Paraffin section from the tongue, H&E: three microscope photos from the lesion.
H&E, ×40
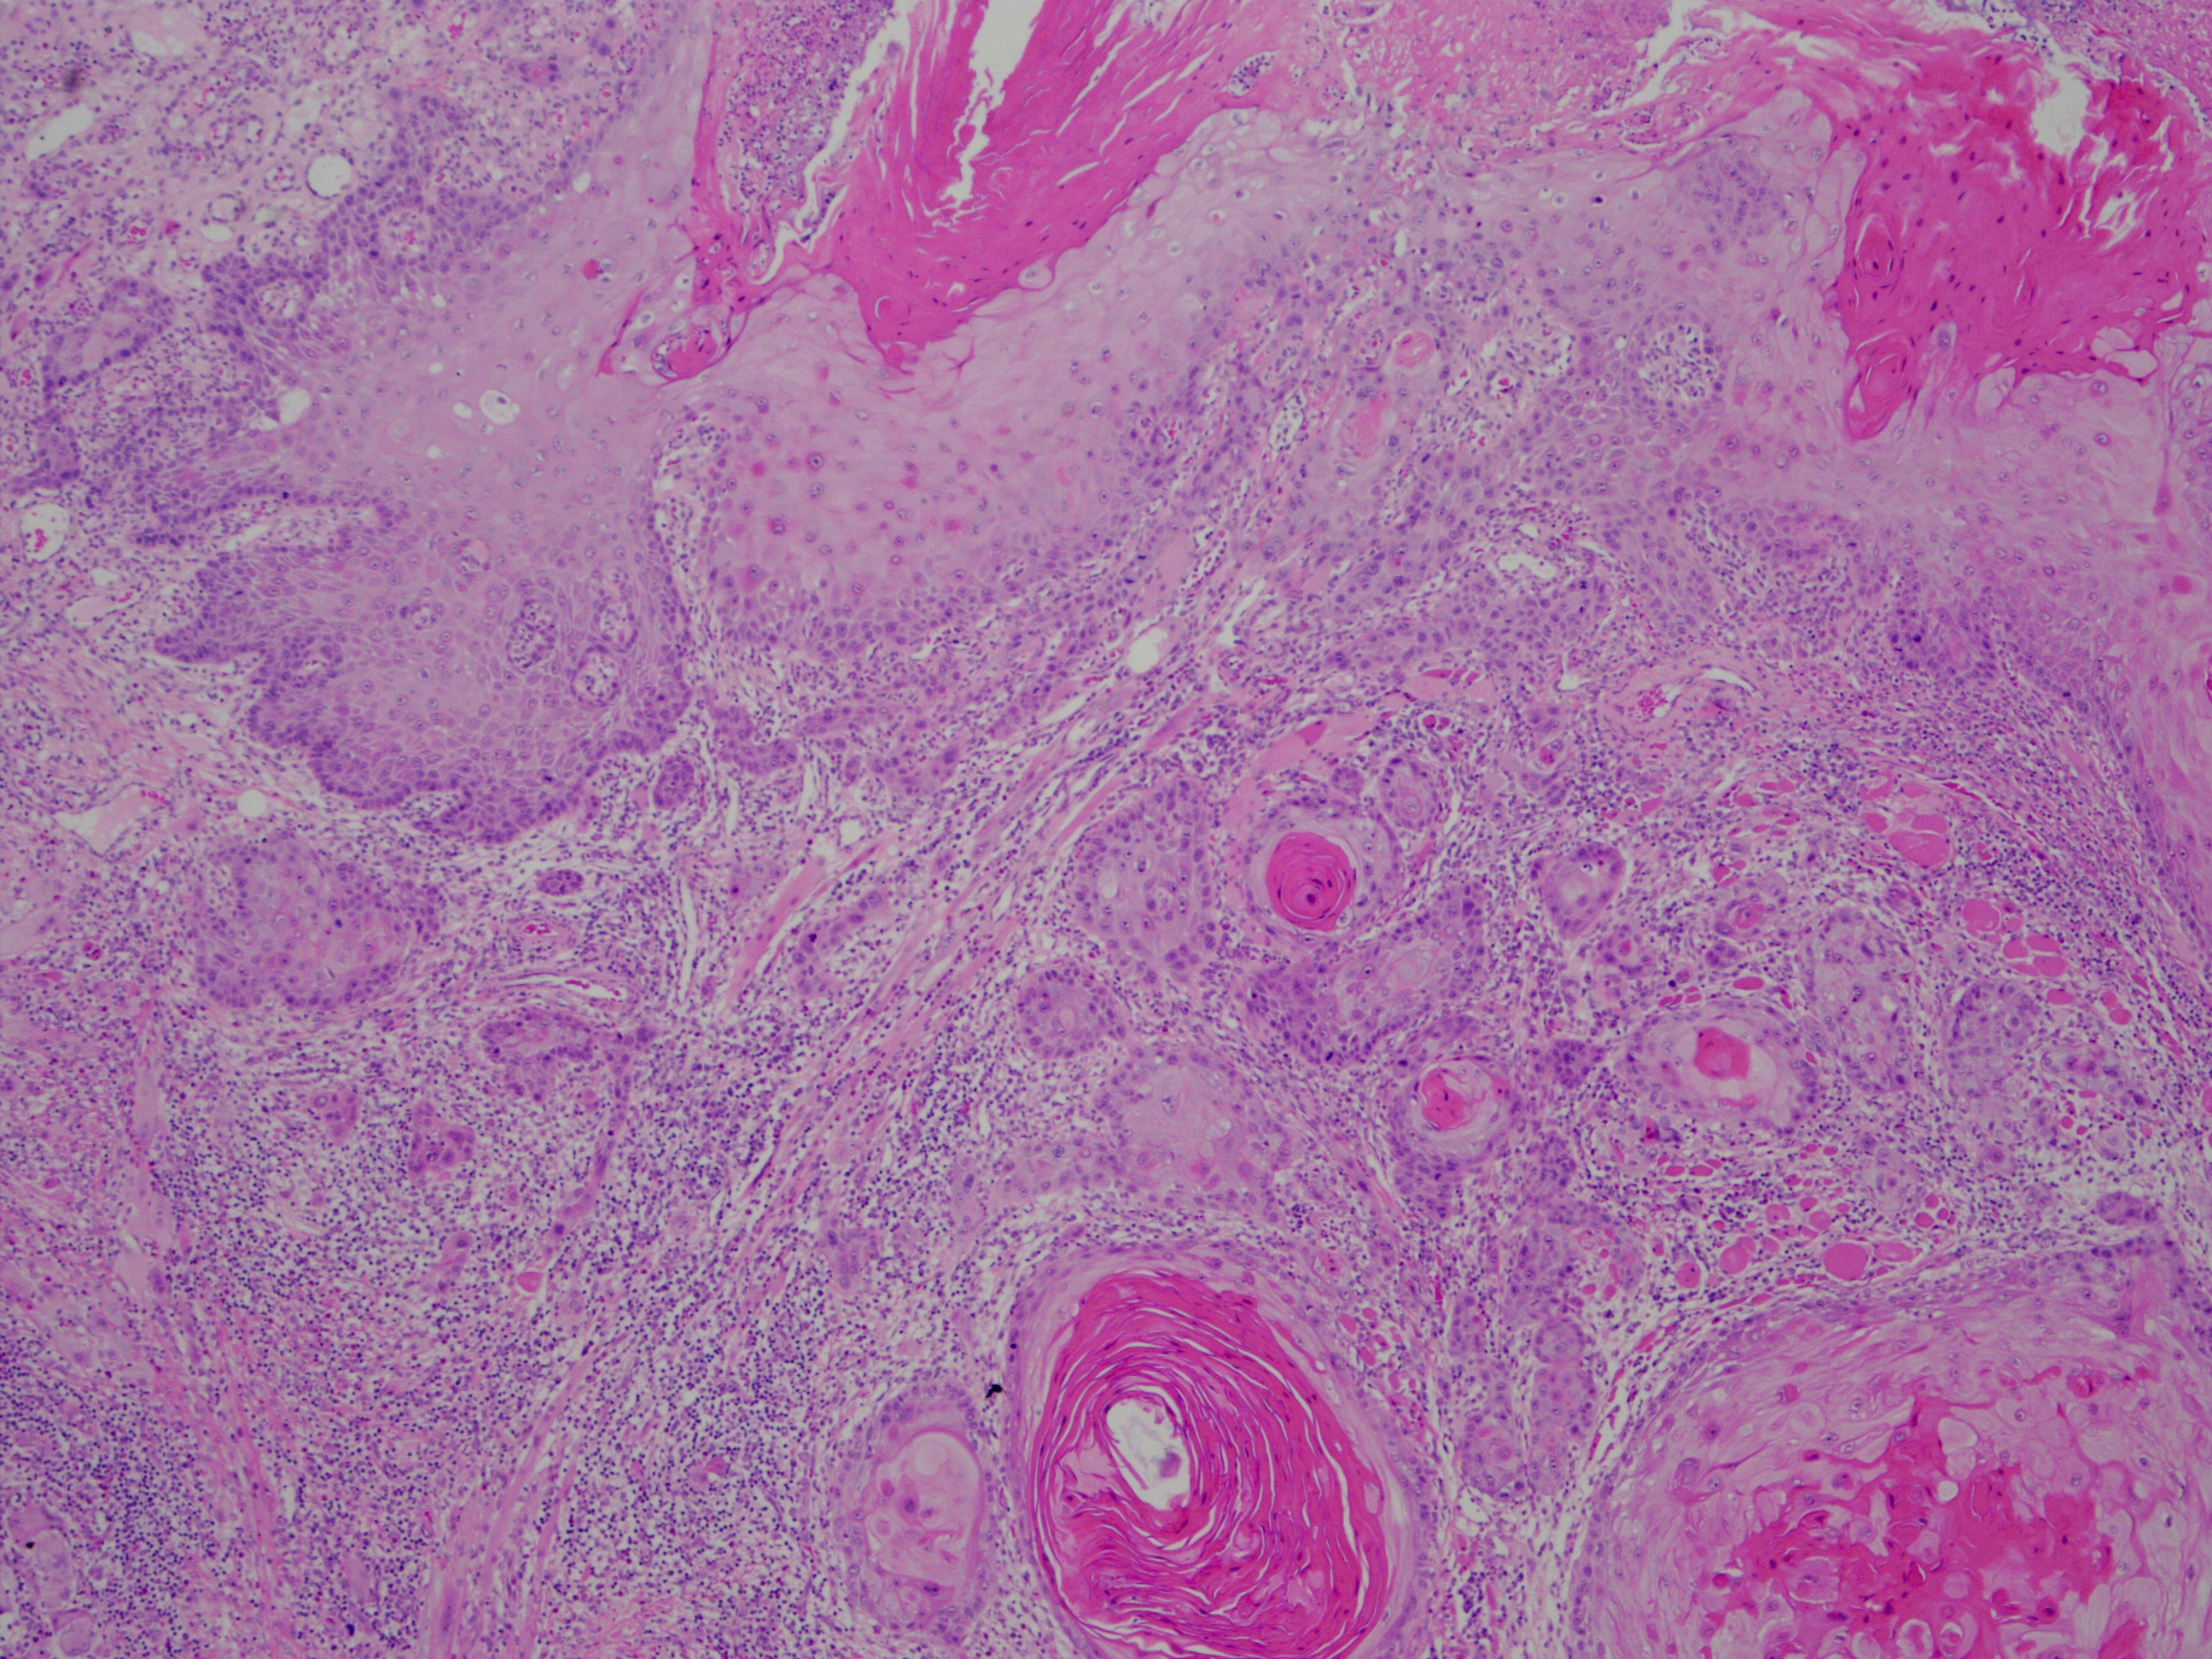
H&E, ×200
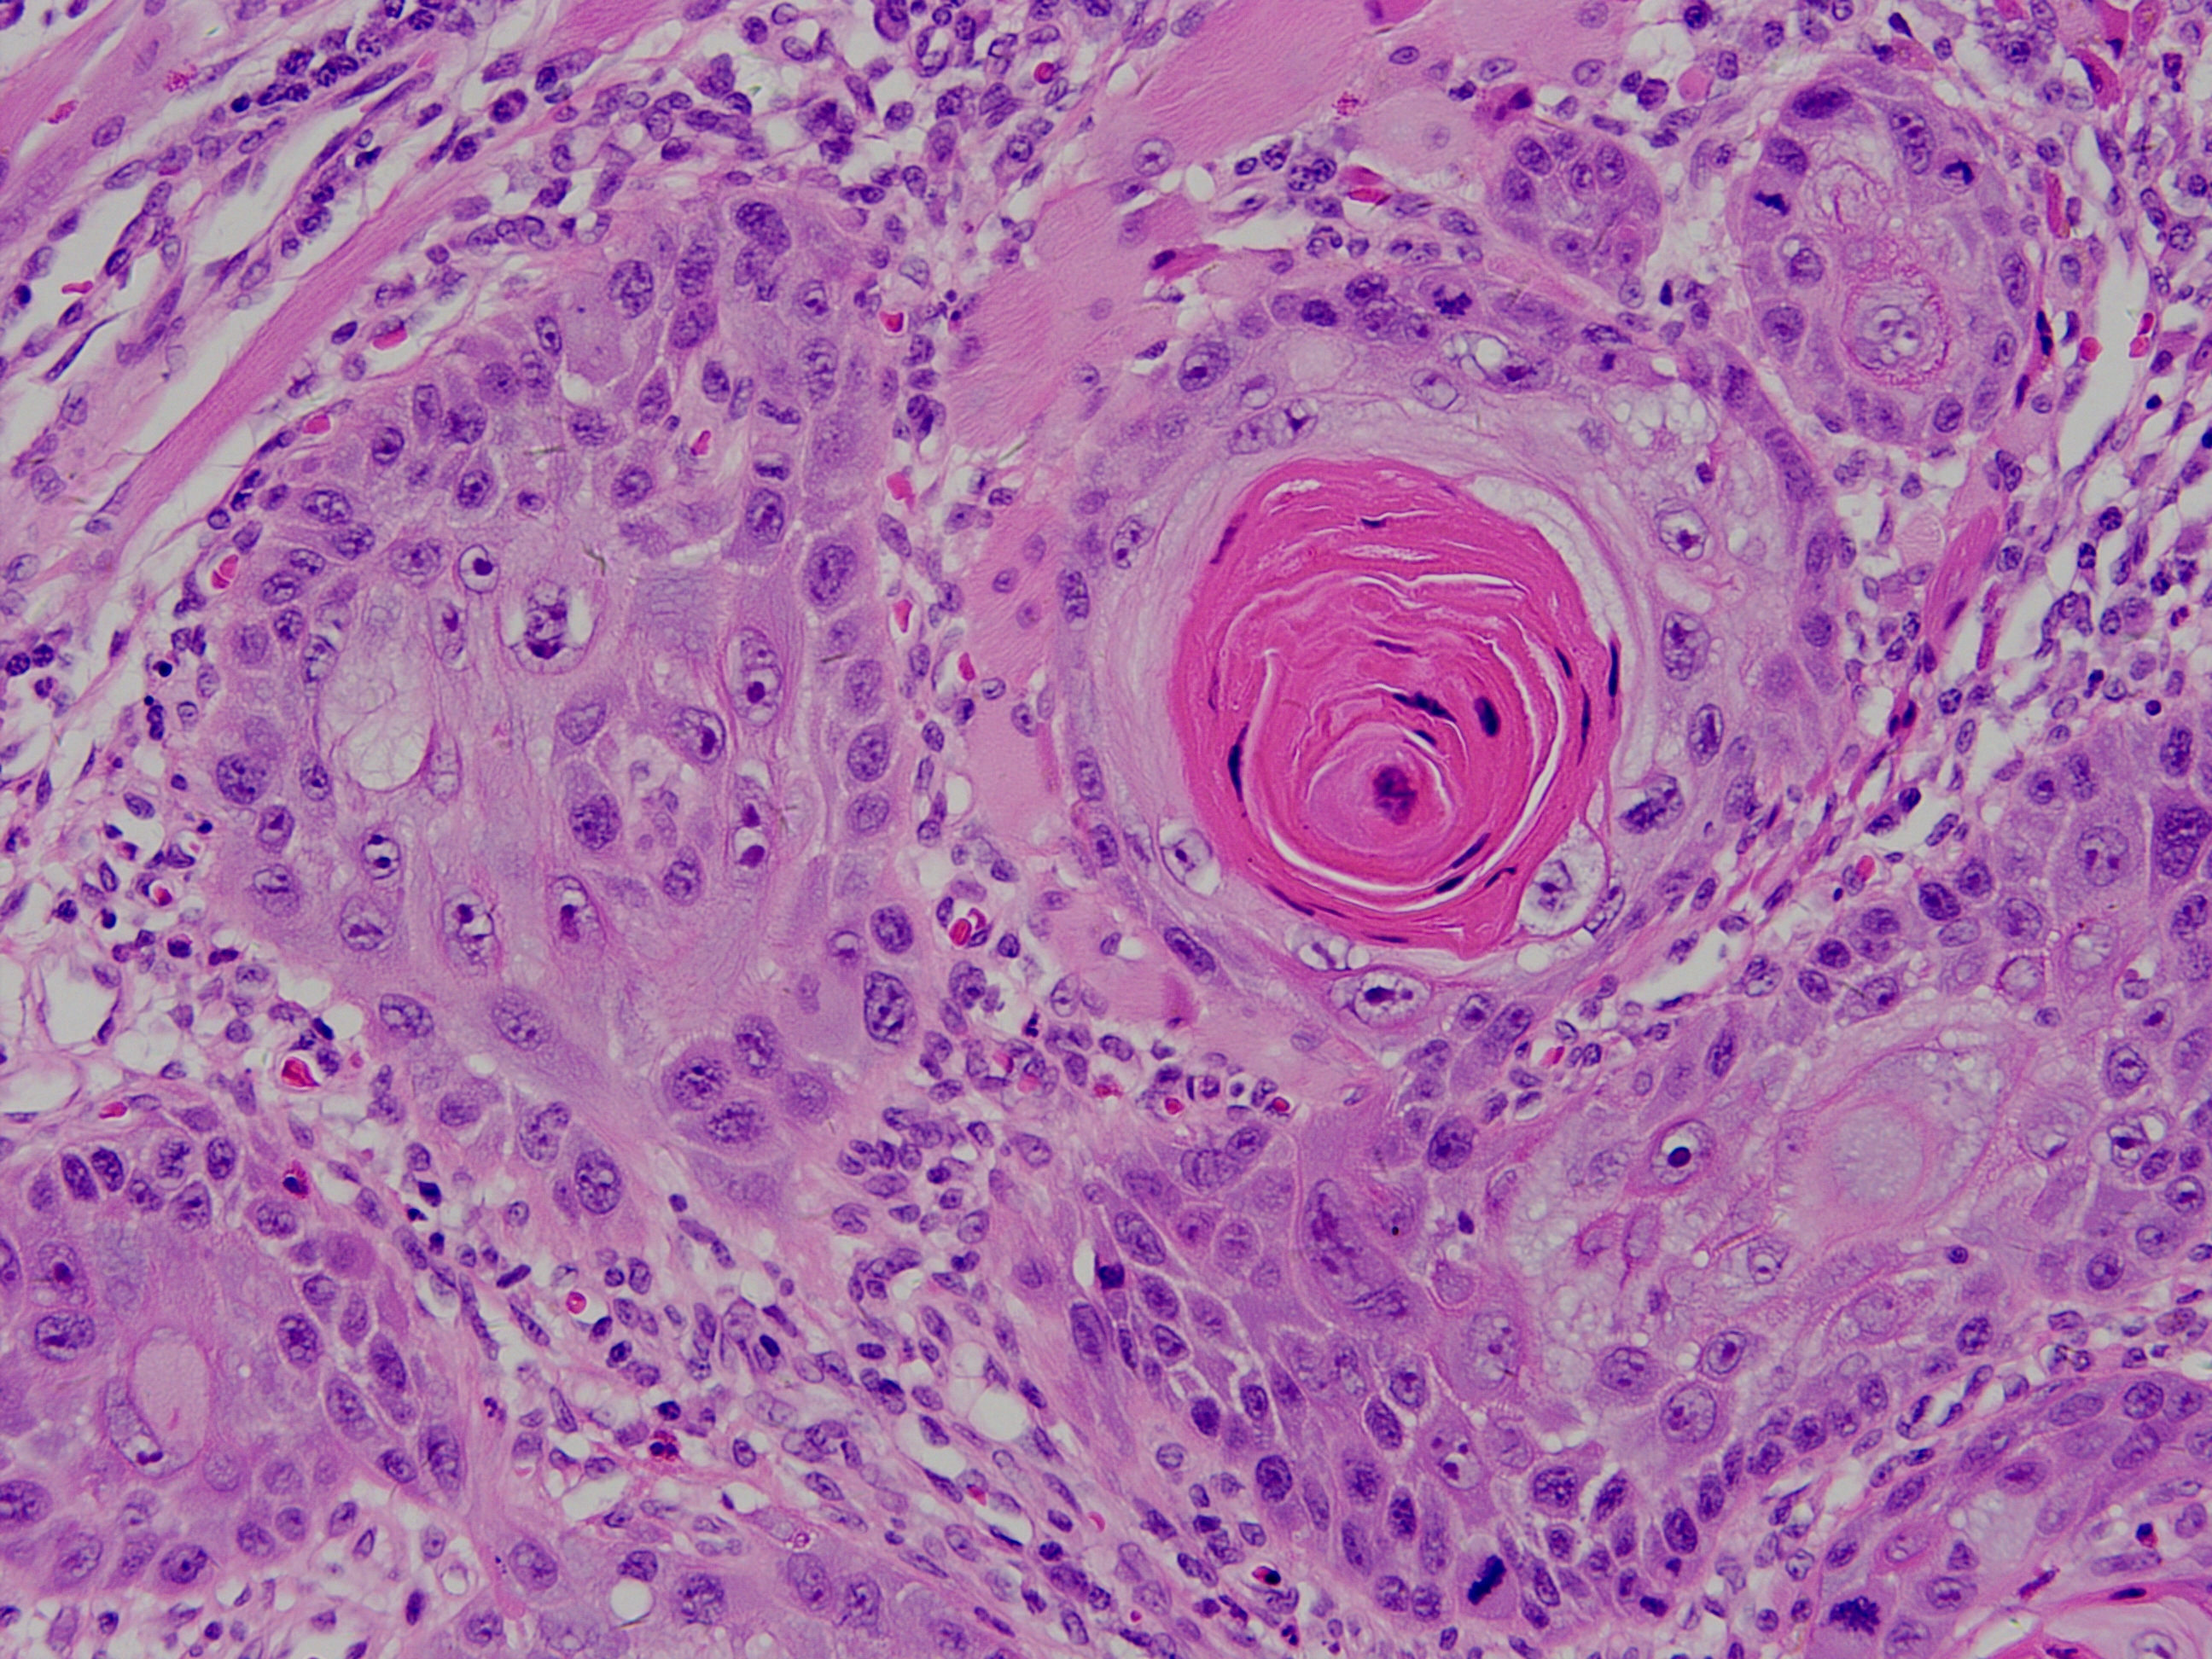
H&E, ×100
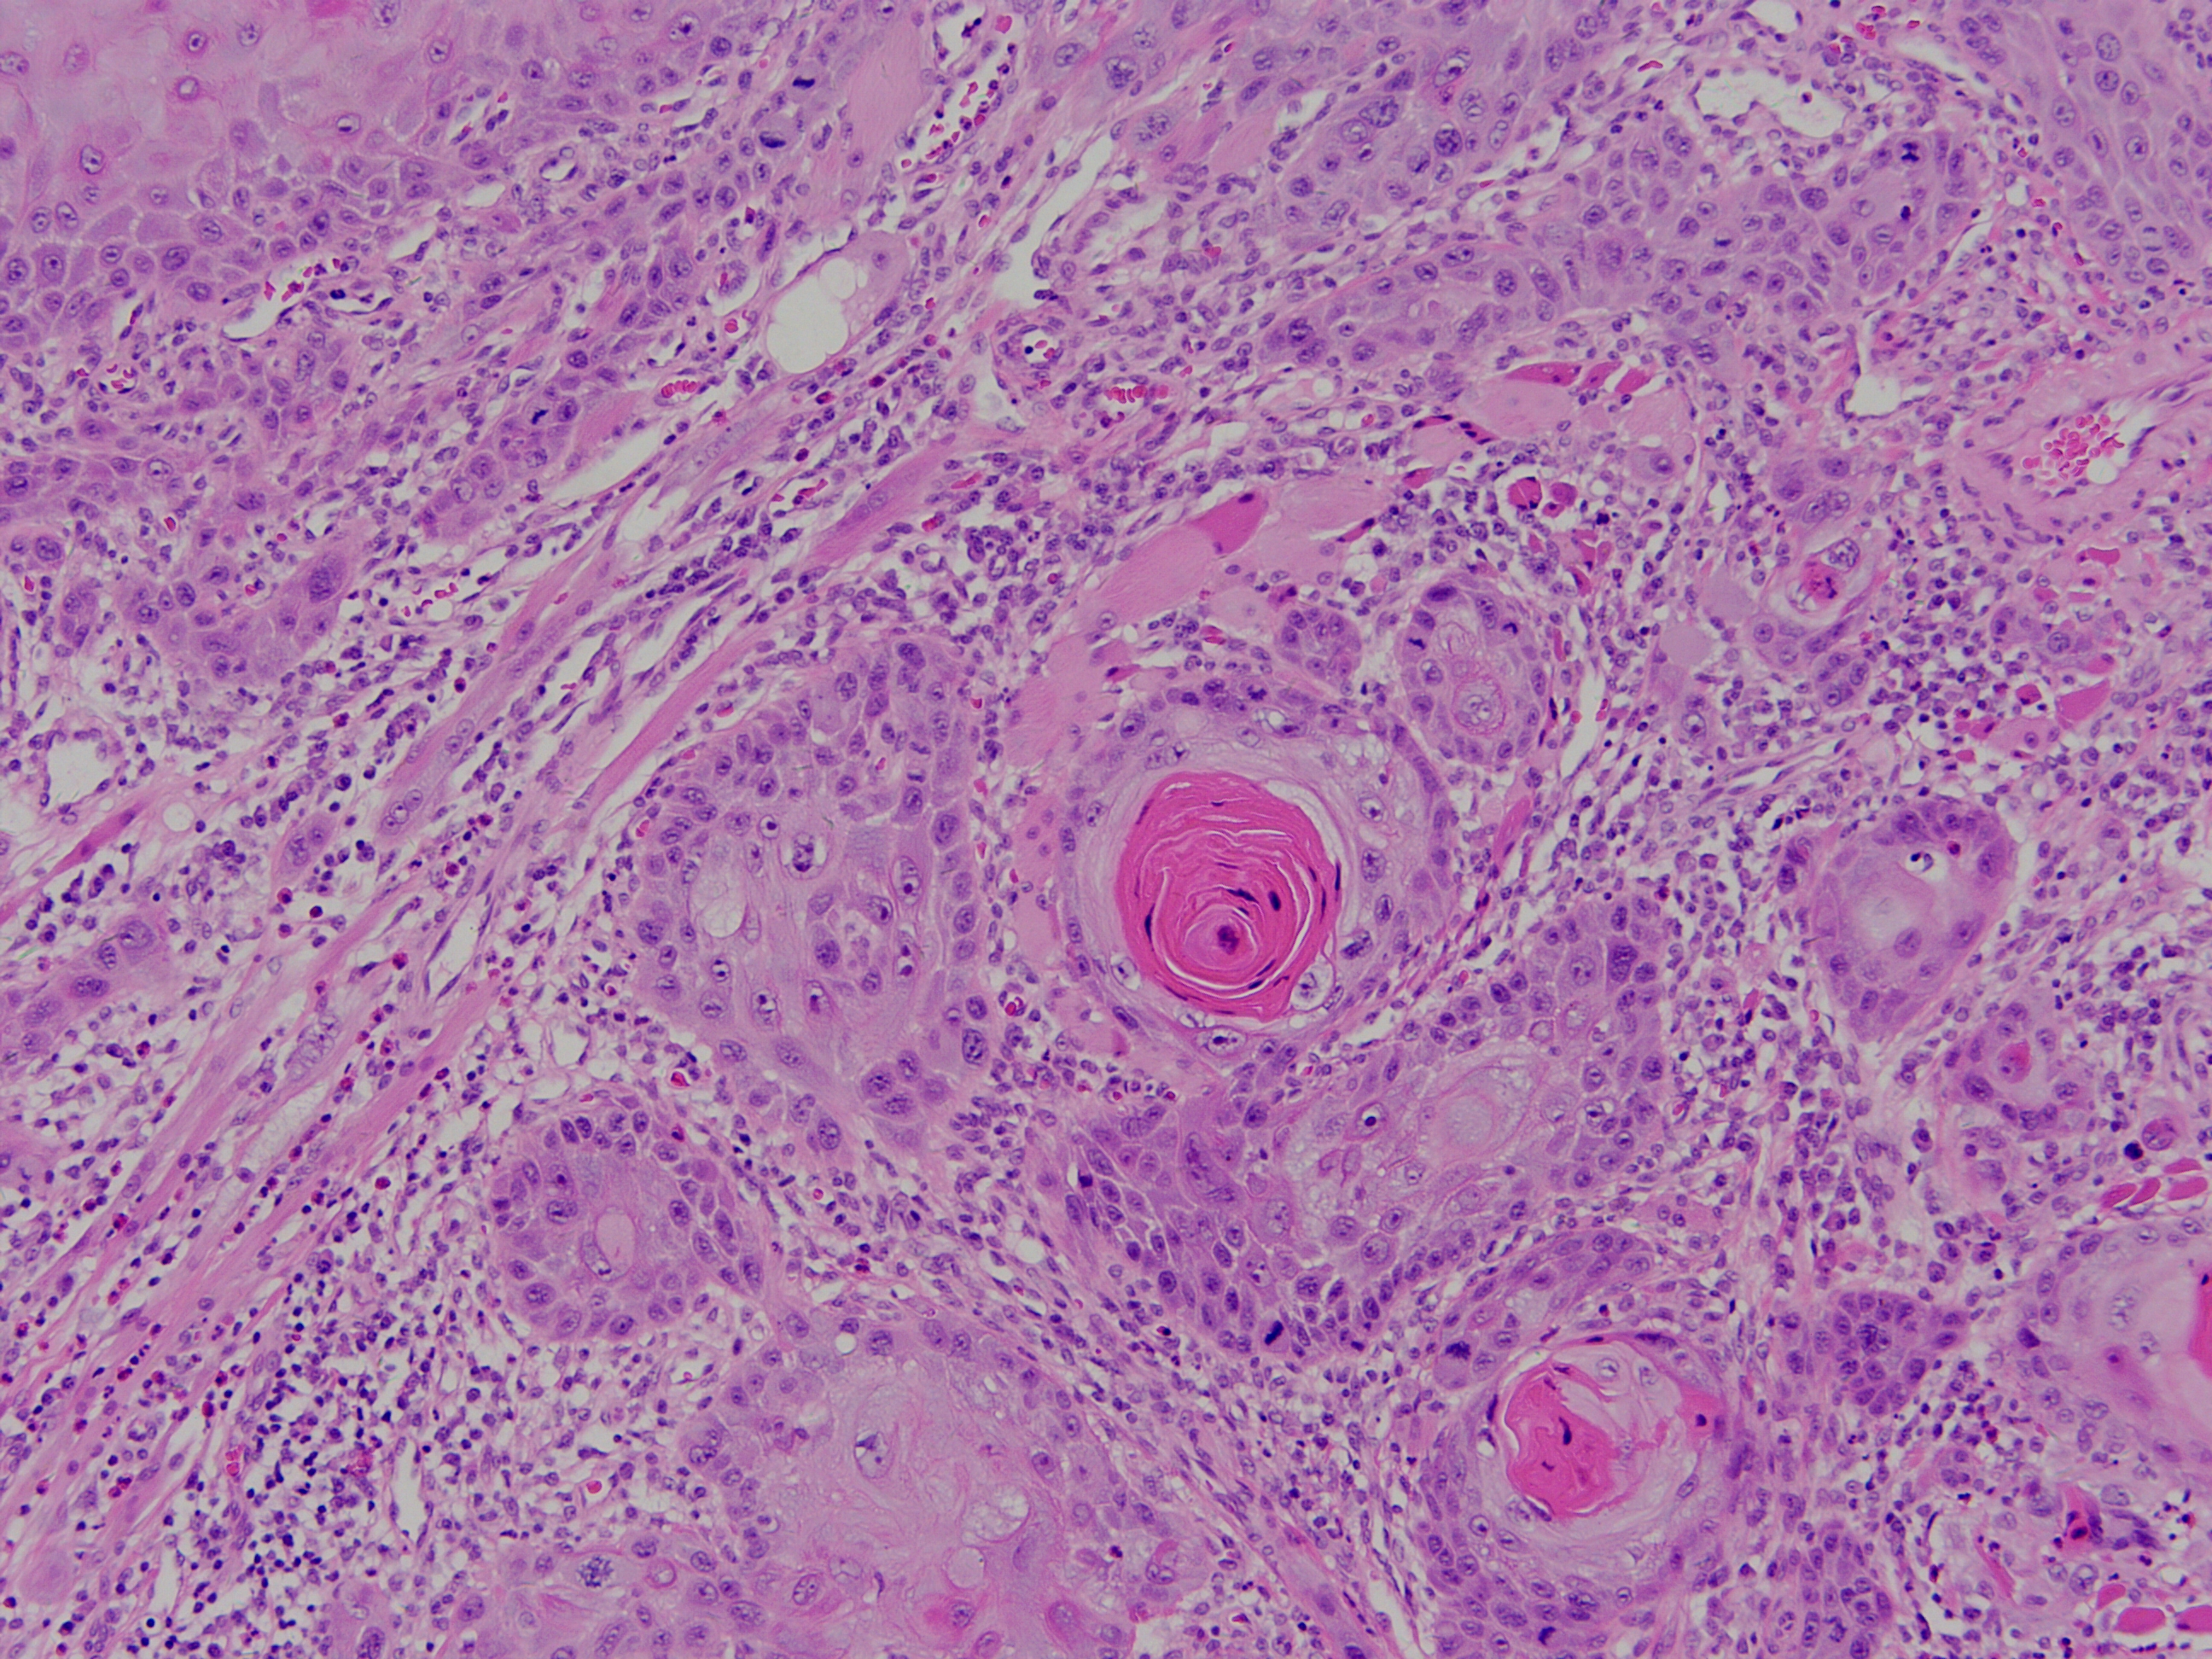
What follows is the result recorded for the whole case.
The diagnosis is moderately differentiated oral squamous cell carcinoma.